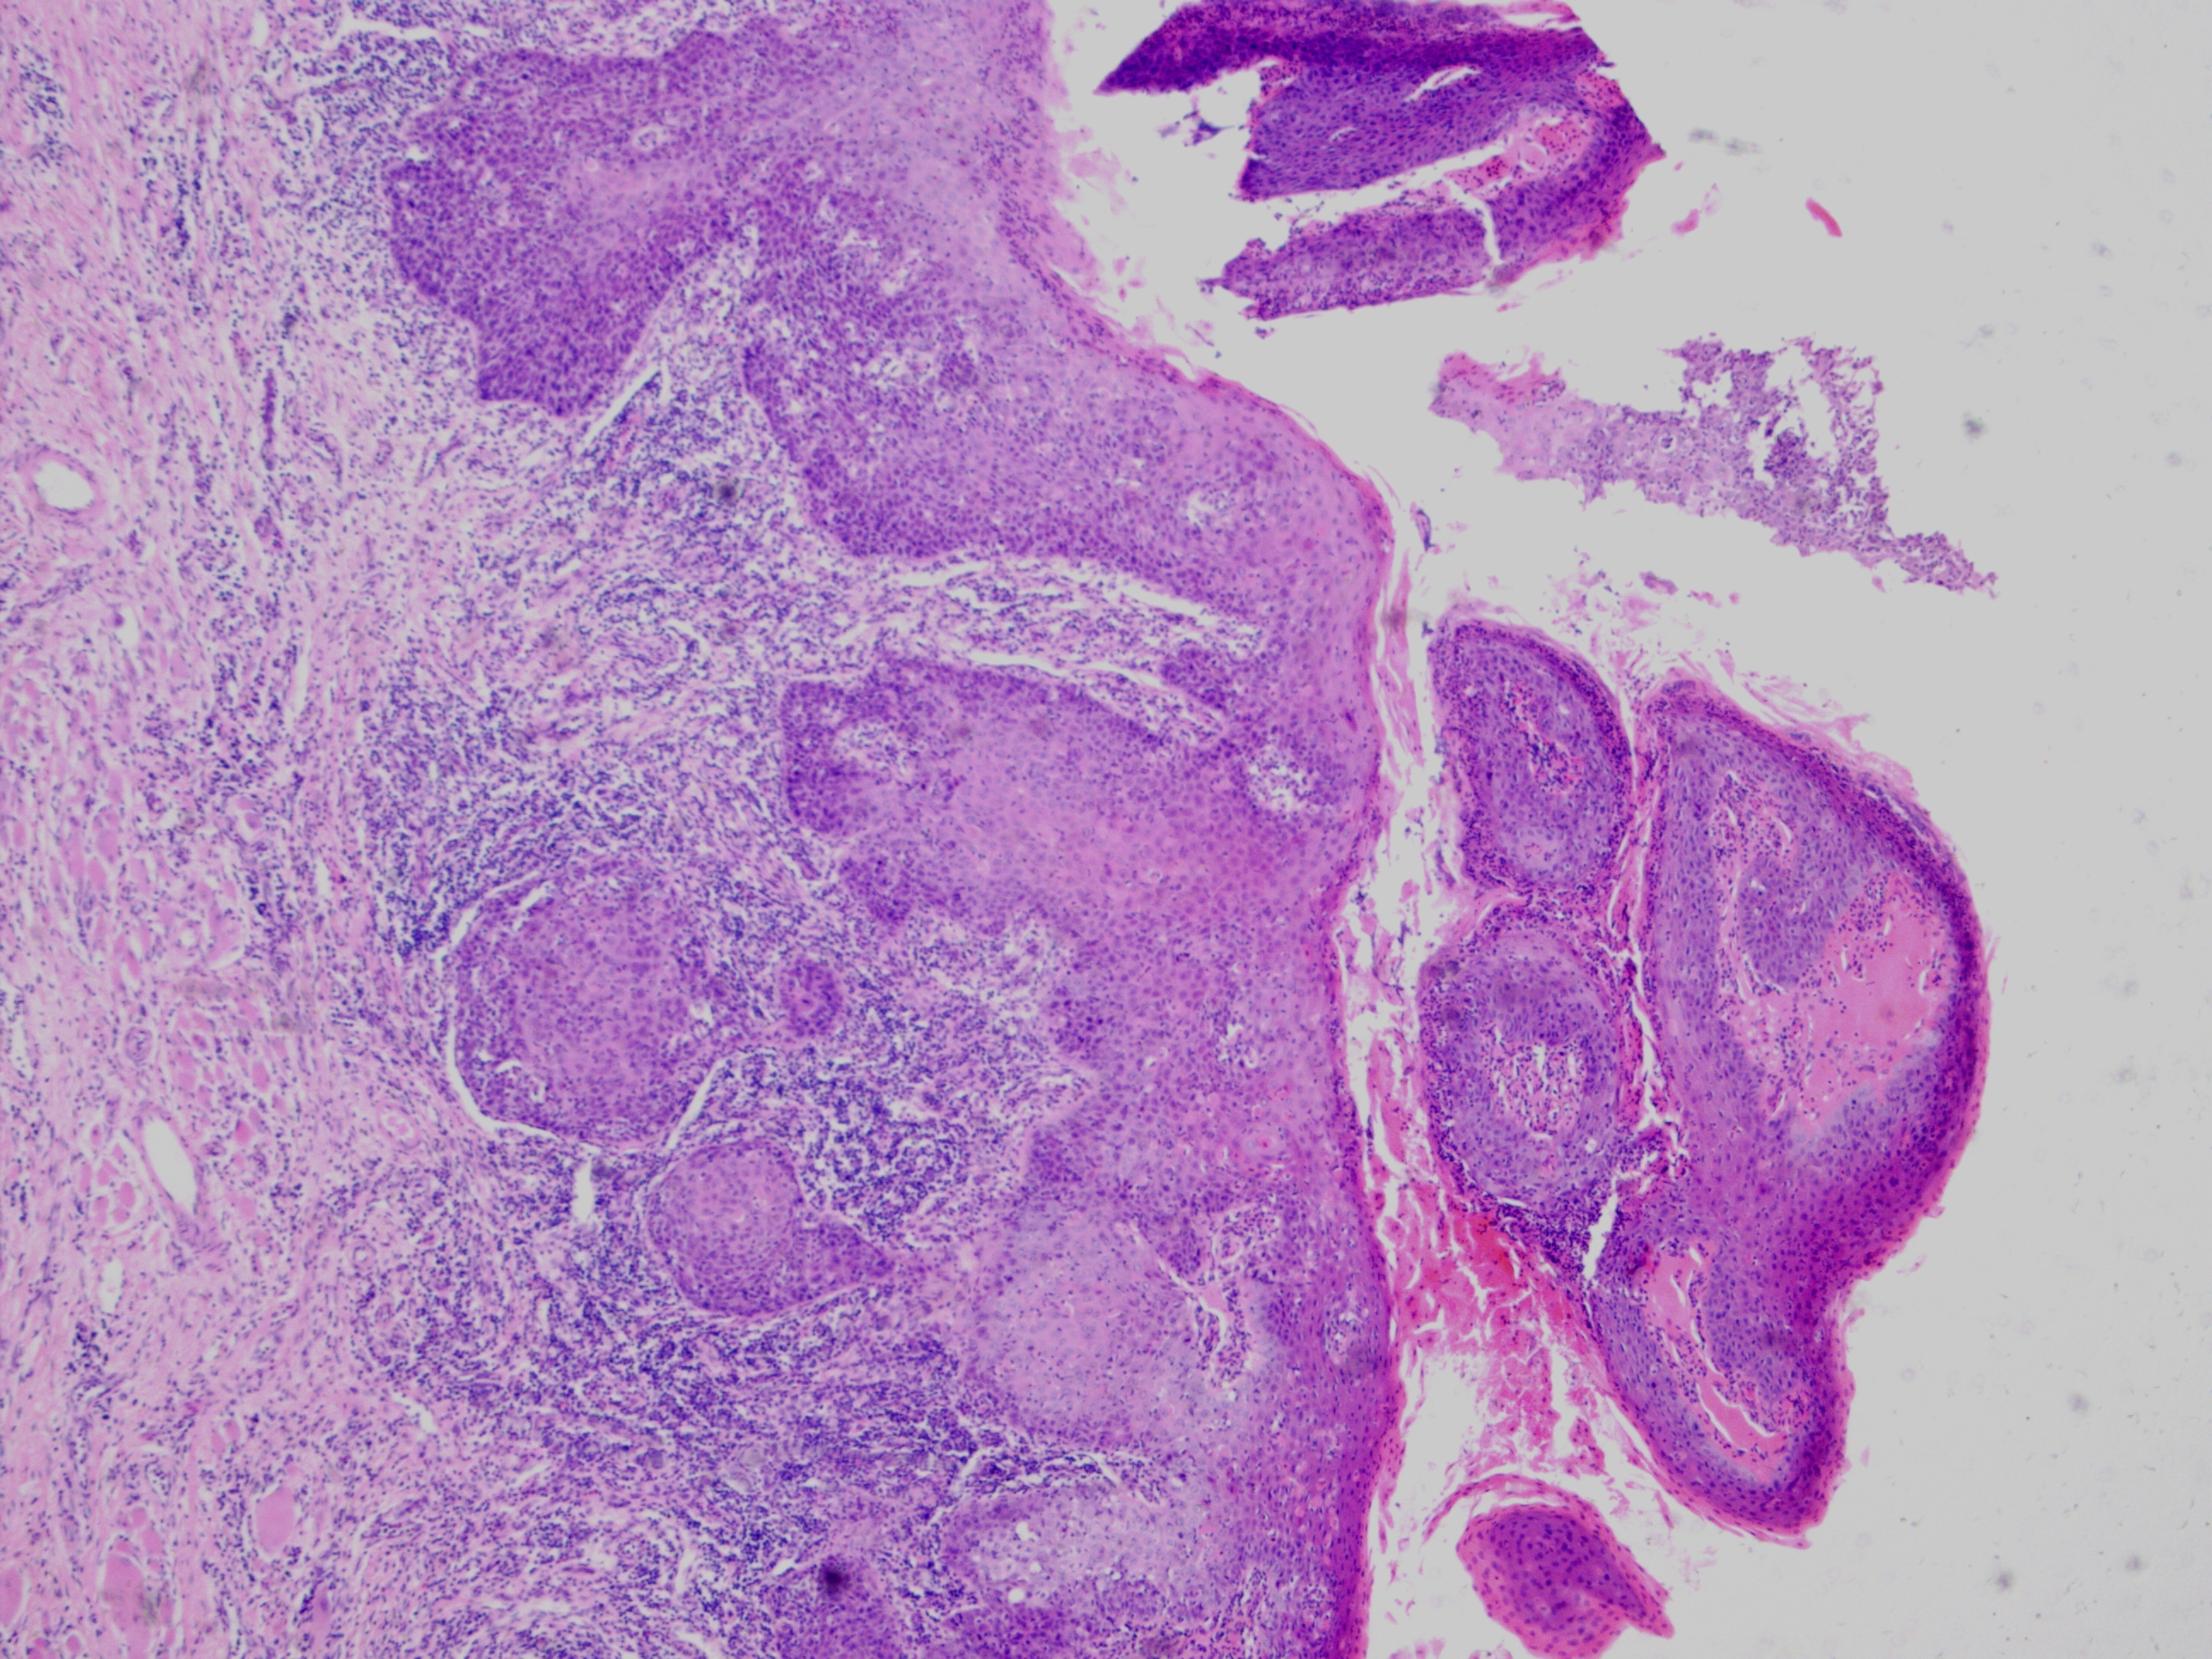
(H&E, total magnification 40×)
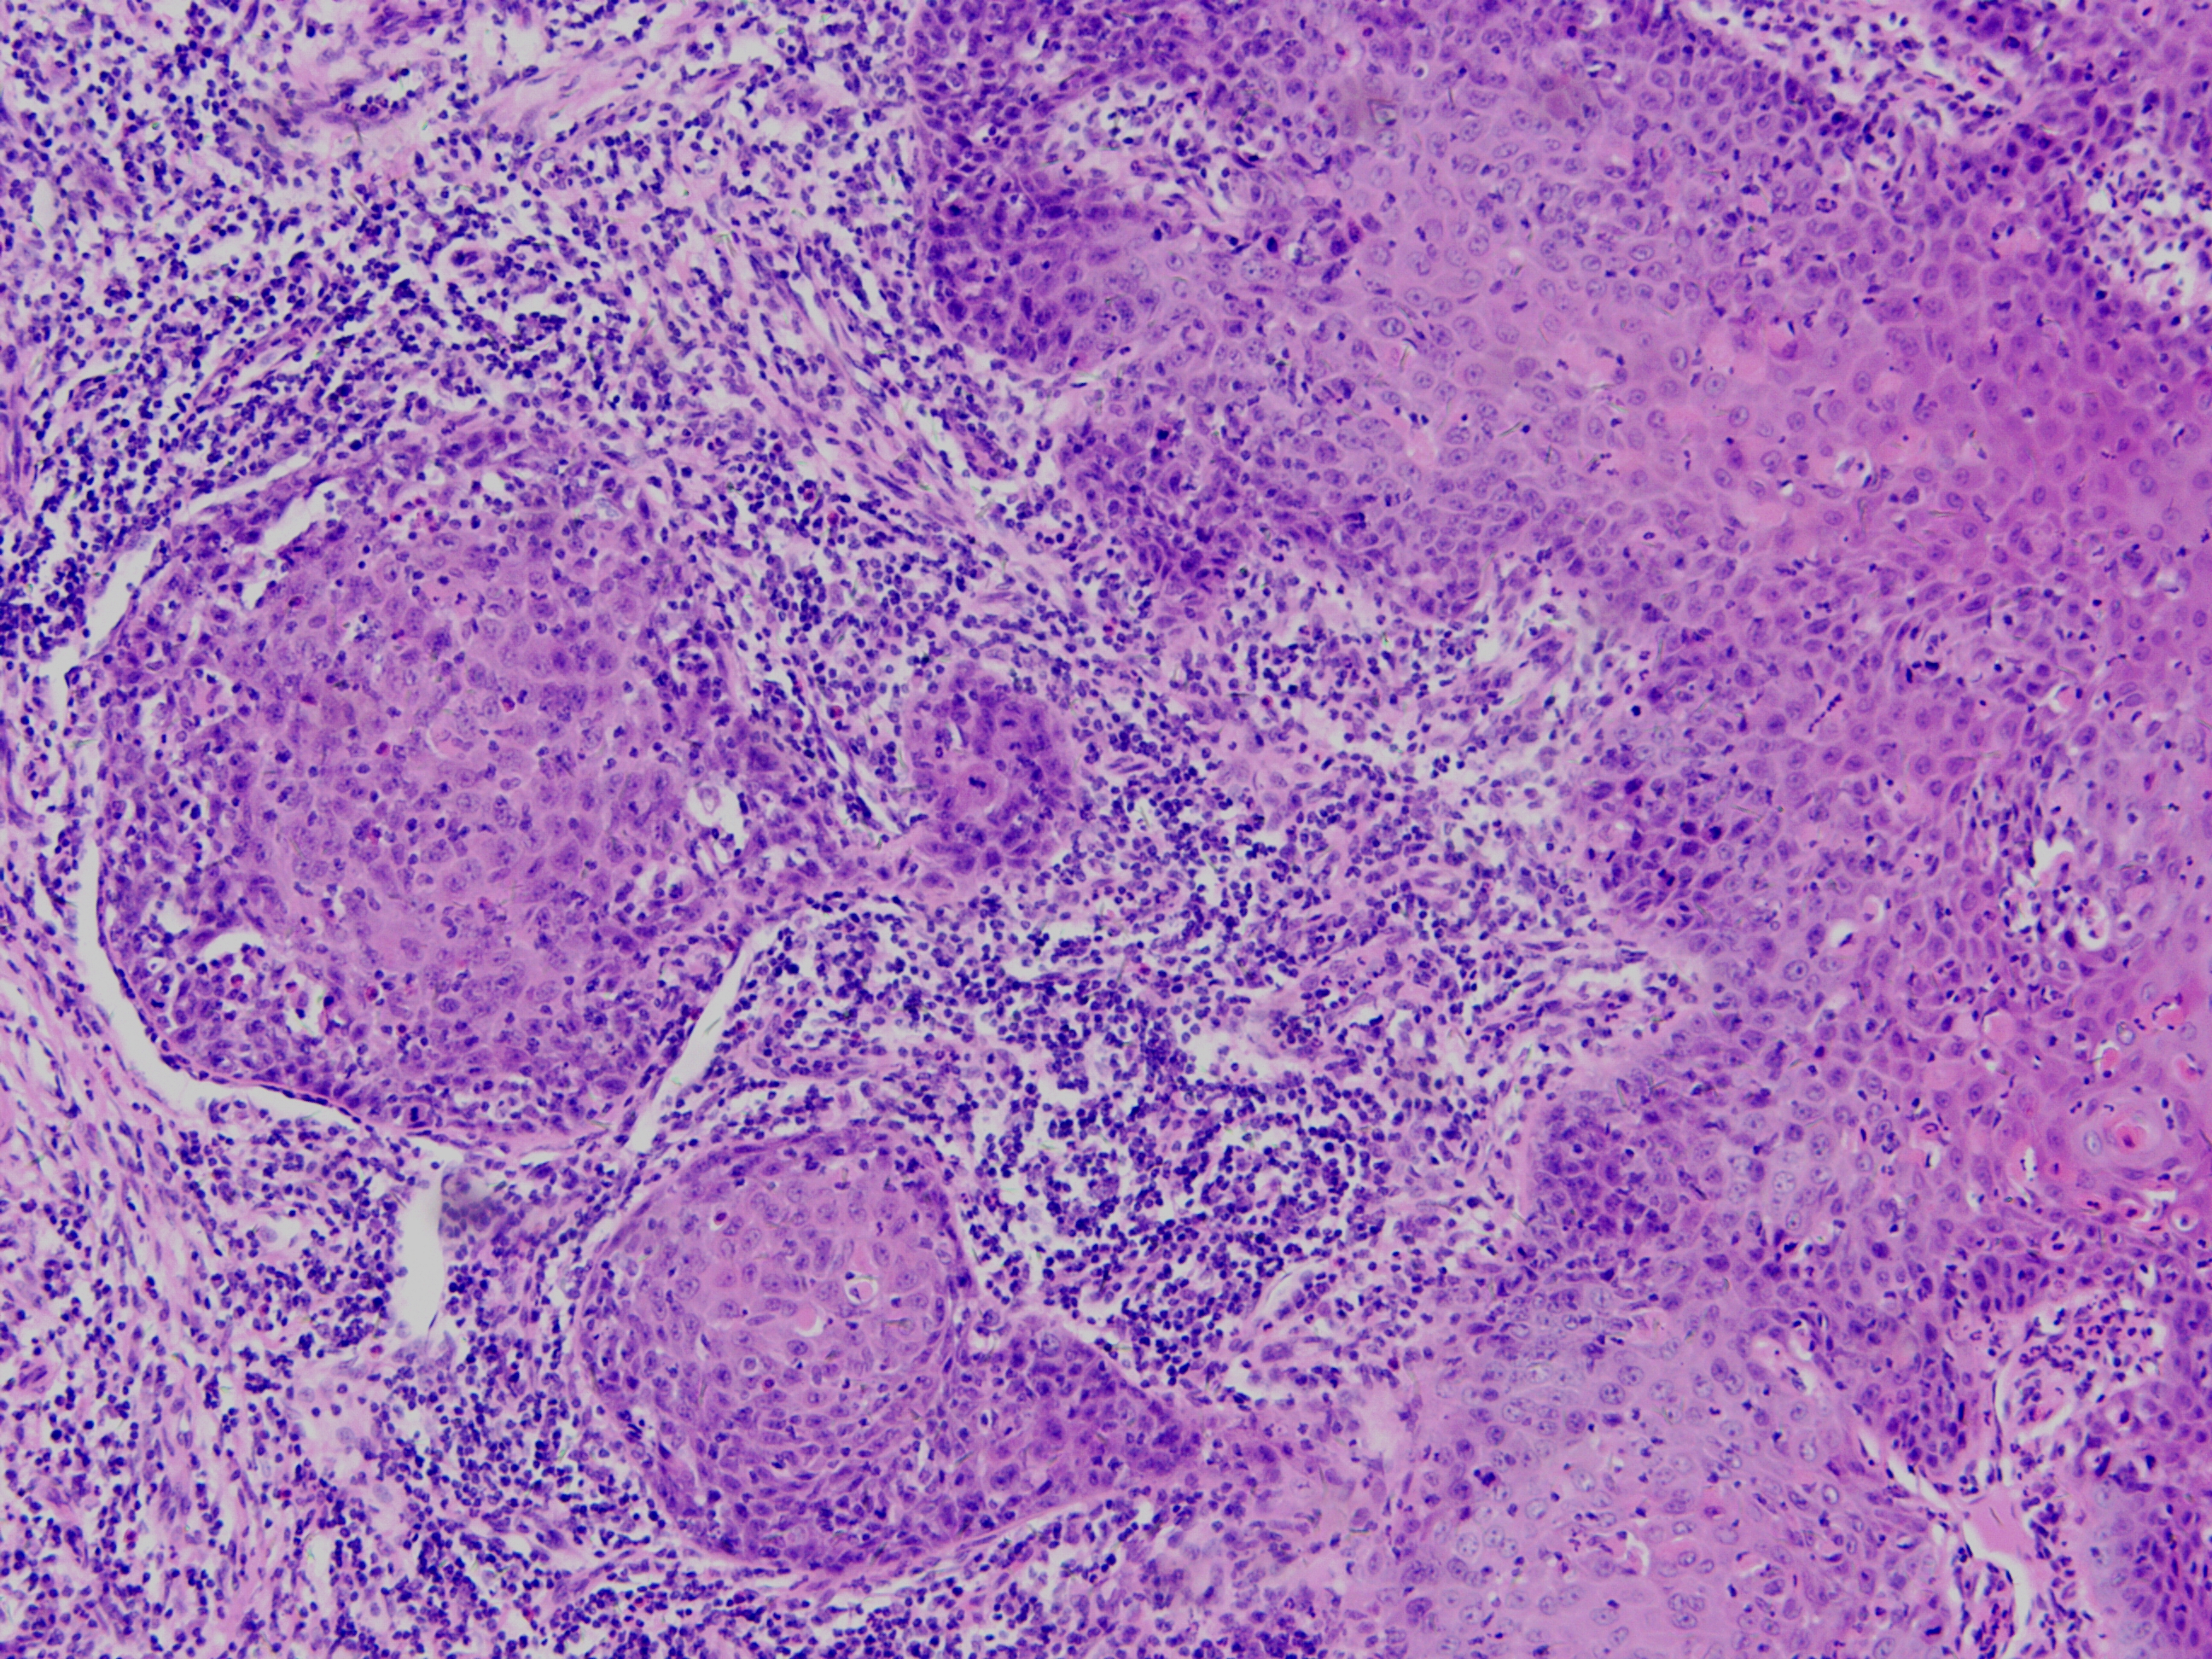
(H&E, total magnification 100×)
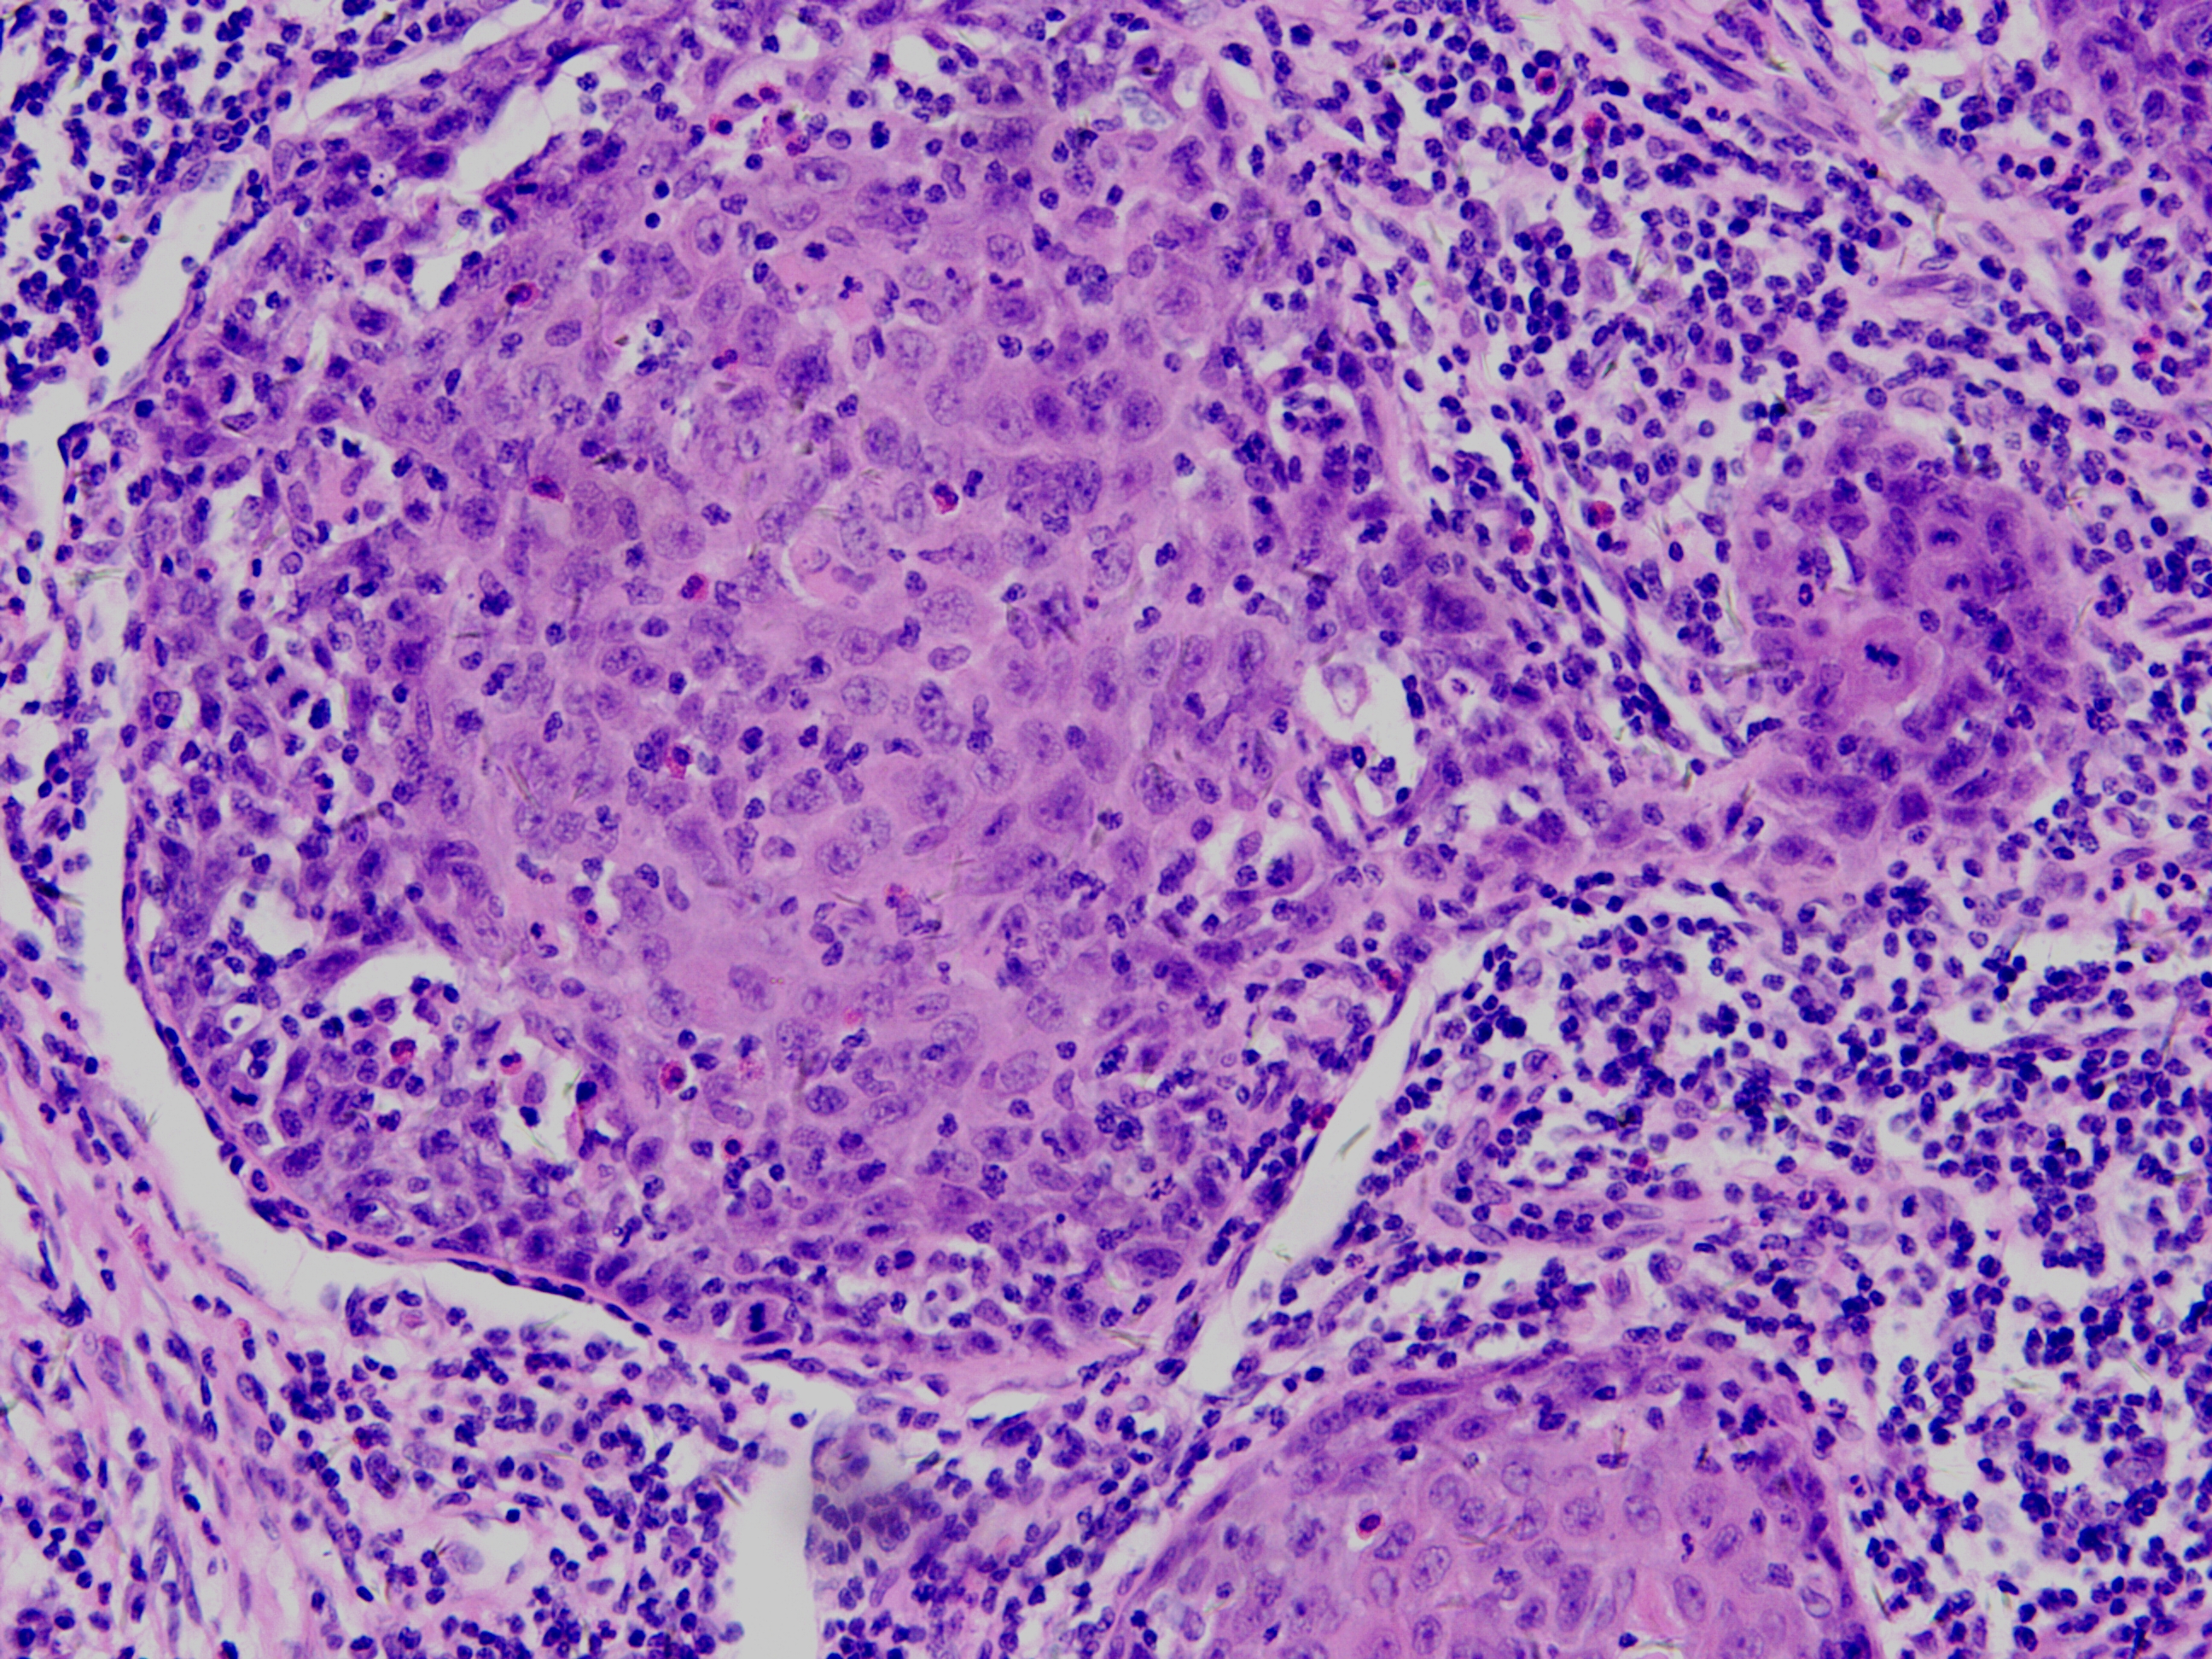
(H&E, total magnification 200×)
Histology of a lesion of the tongue (H&E). The pathologist photographed the lesion.
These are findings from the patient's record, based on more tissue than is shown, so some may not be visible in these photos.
The diagnosis is squamous cell carcinoma, moderately differentiated. The patient's record lists lymph node metastasis. There is no record of perineural invasion (PNI) or intravascular tumor emboli. The resection margin was clear of tumor.